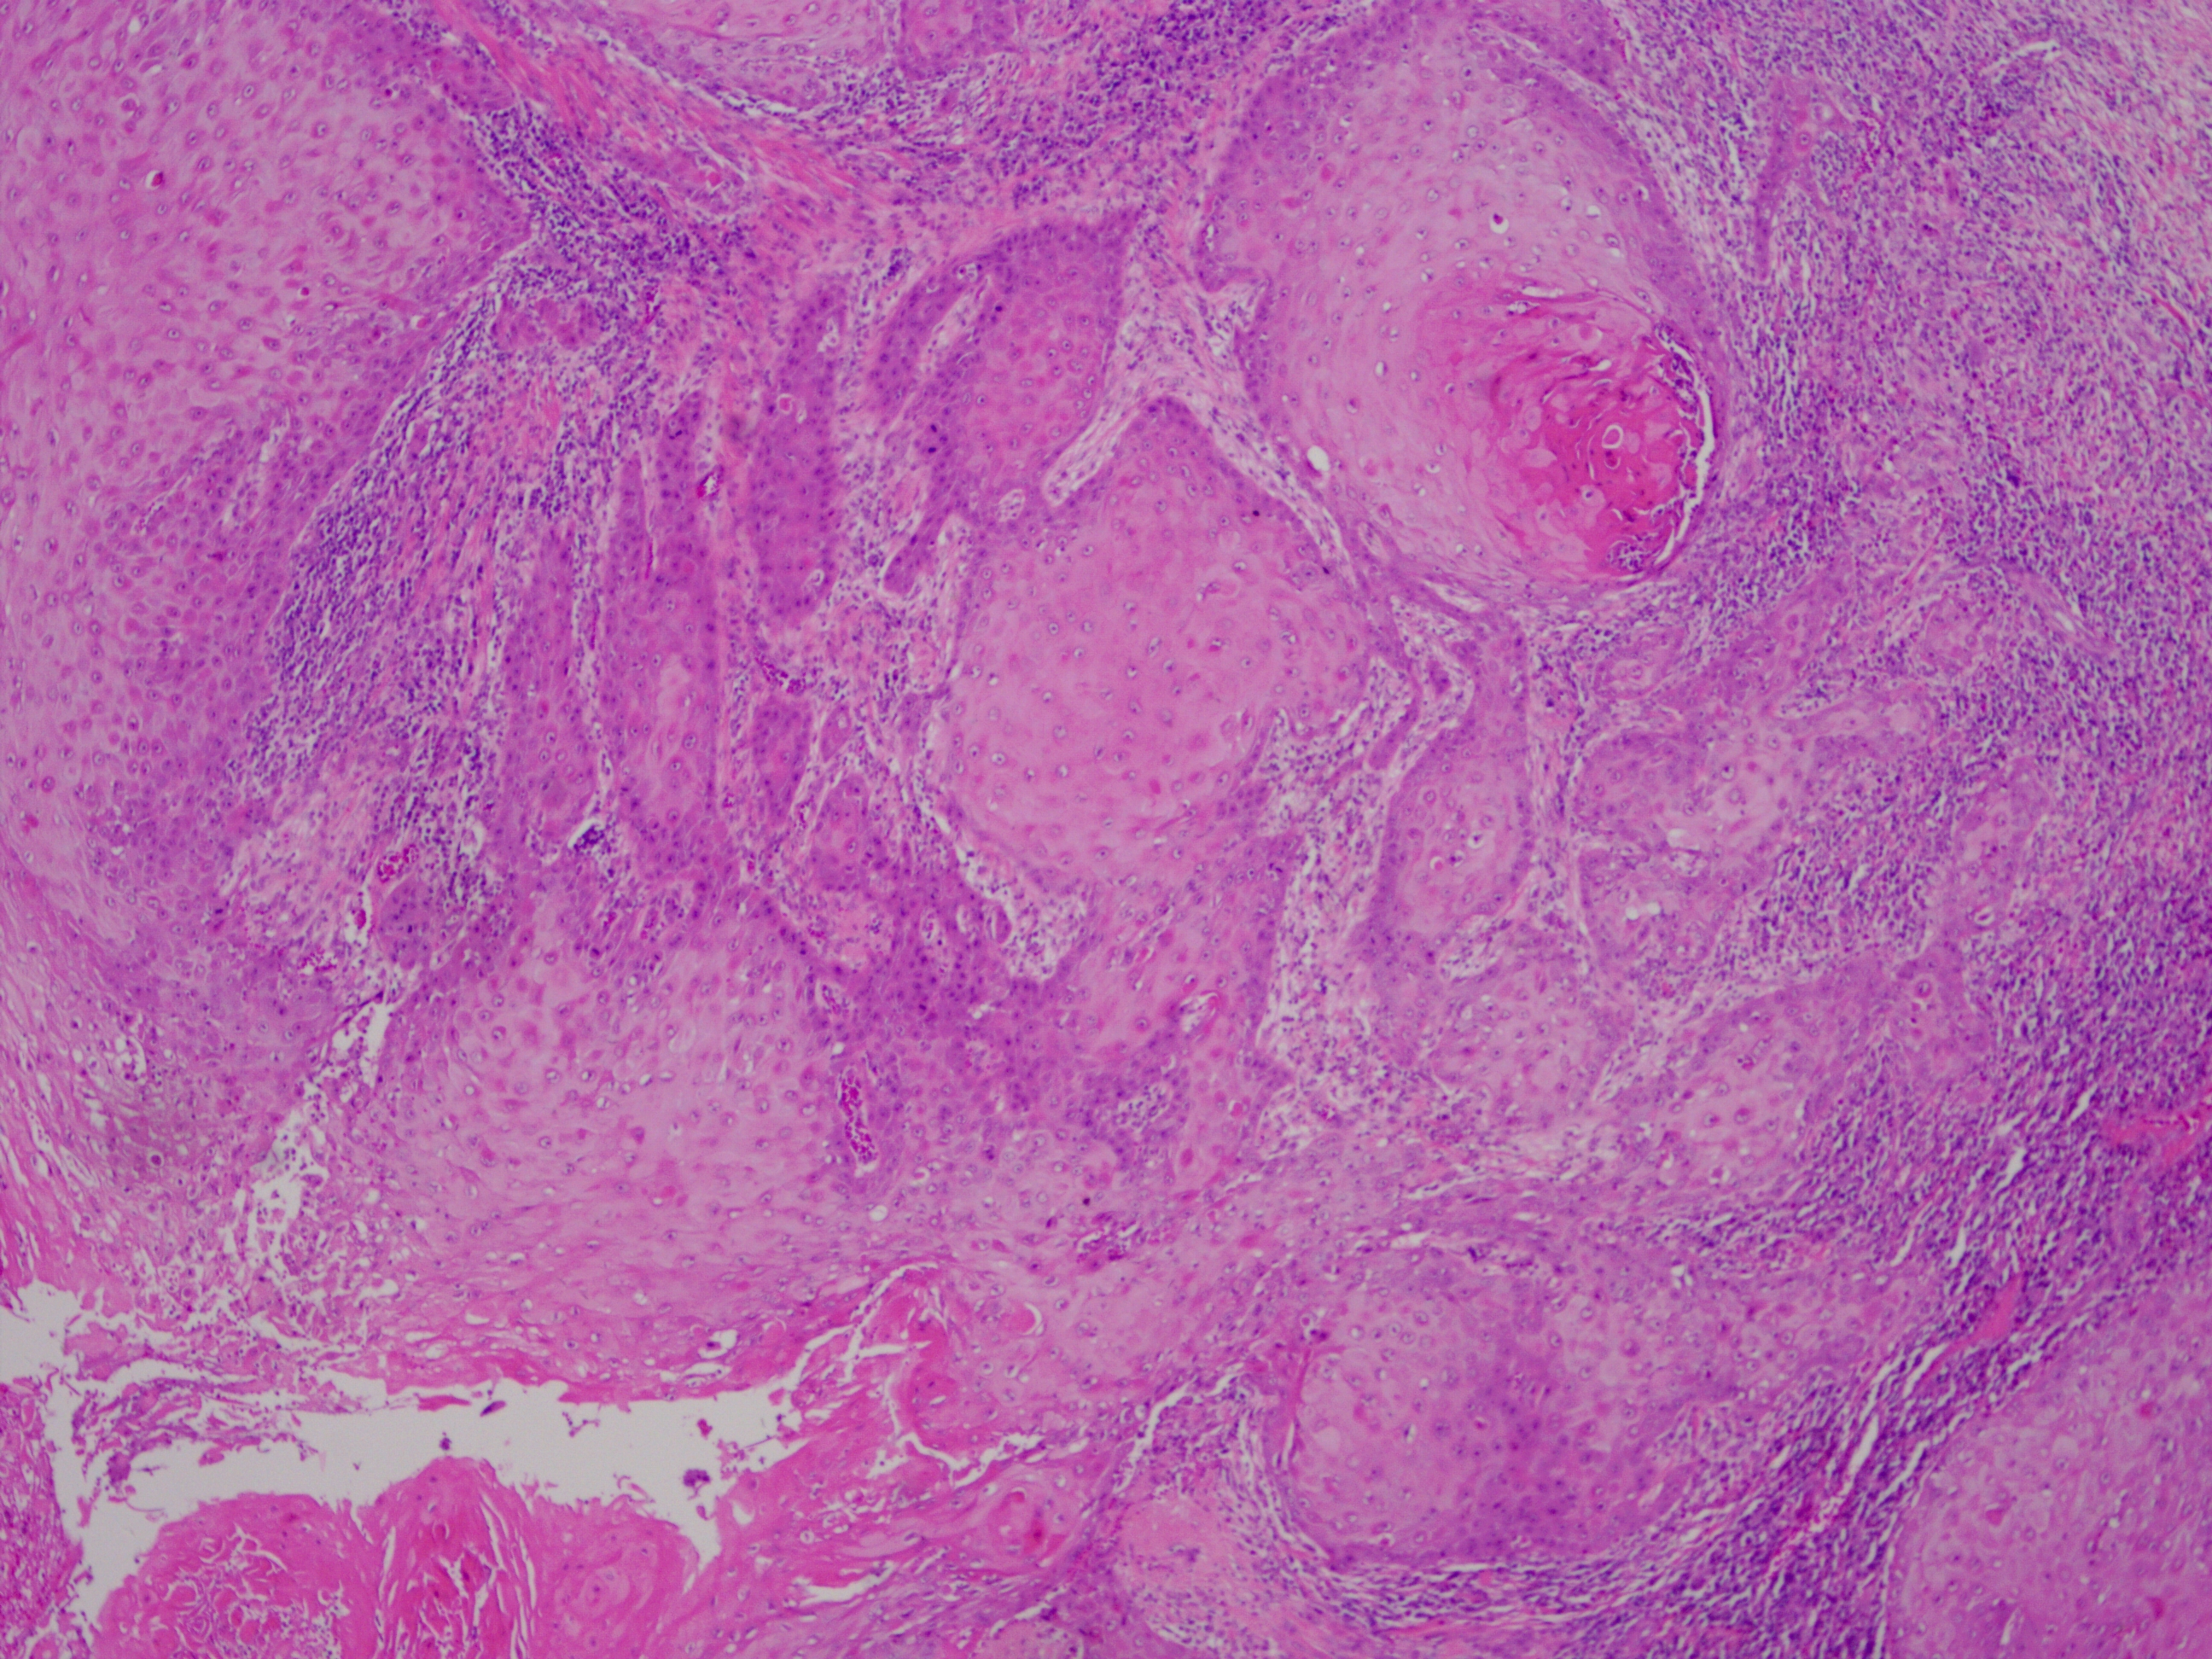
Figure 1. H&E, total magnification 40×.
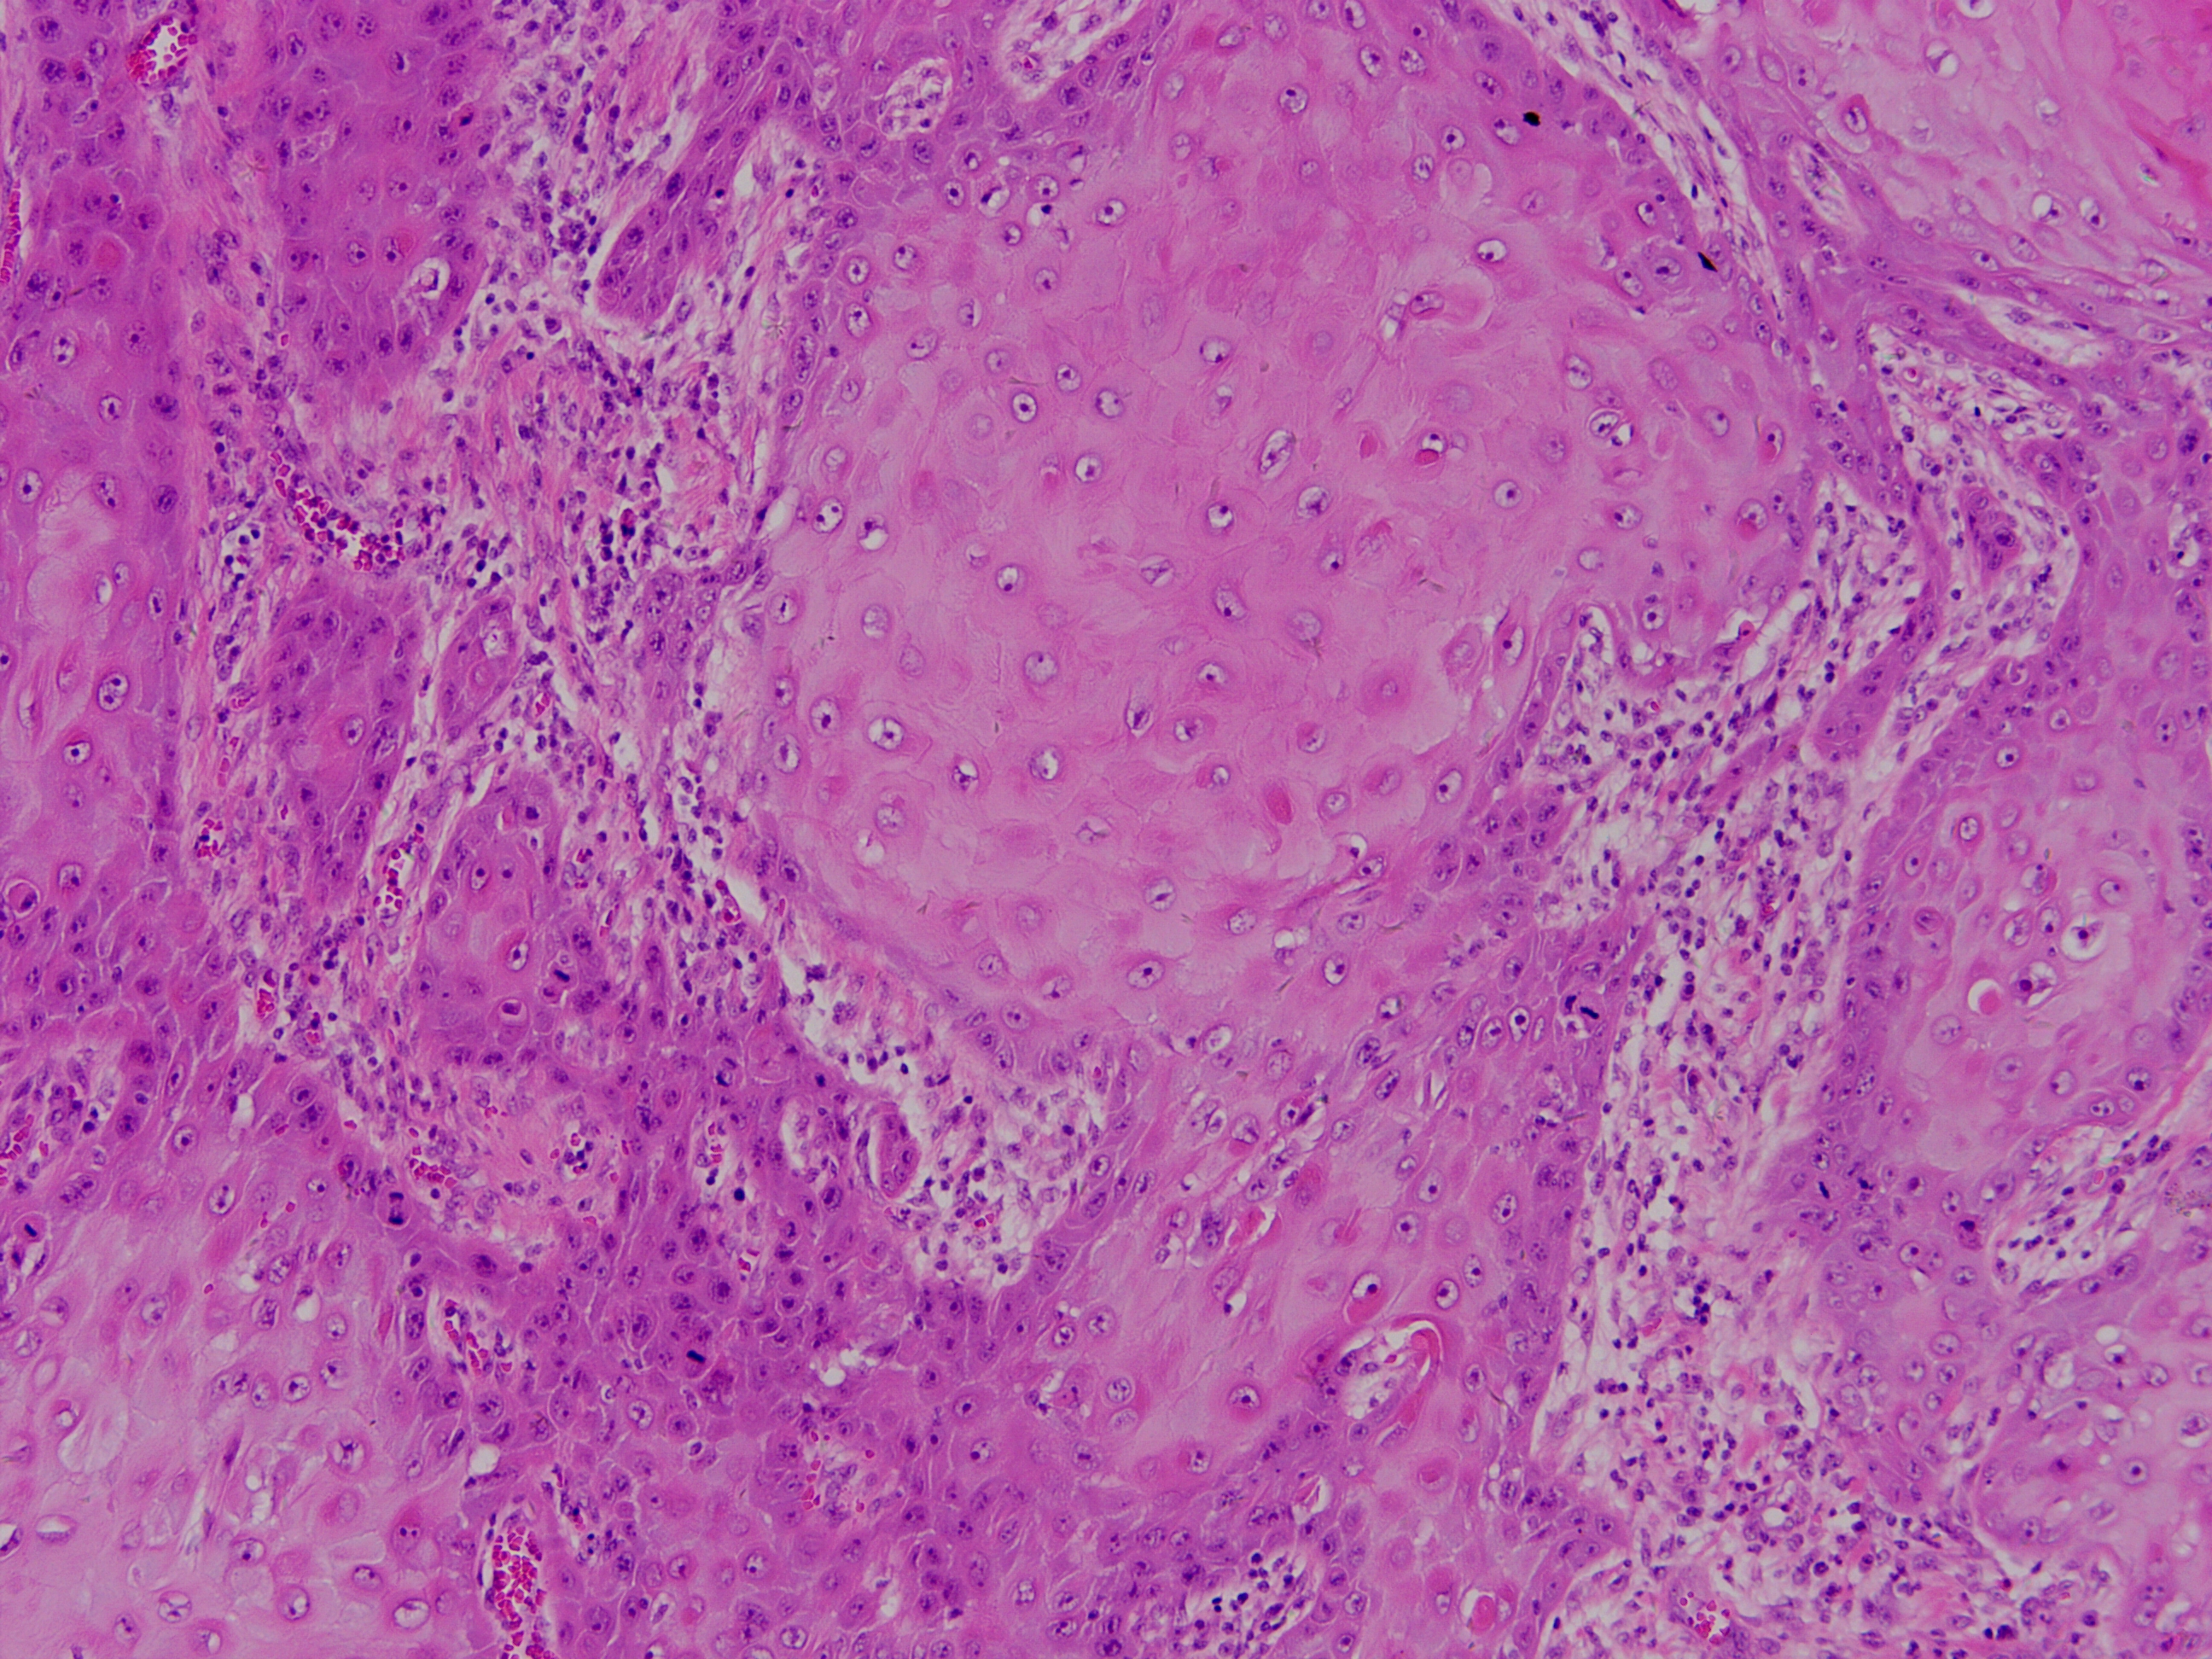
Figure 2. H&E, total magnification 100×.
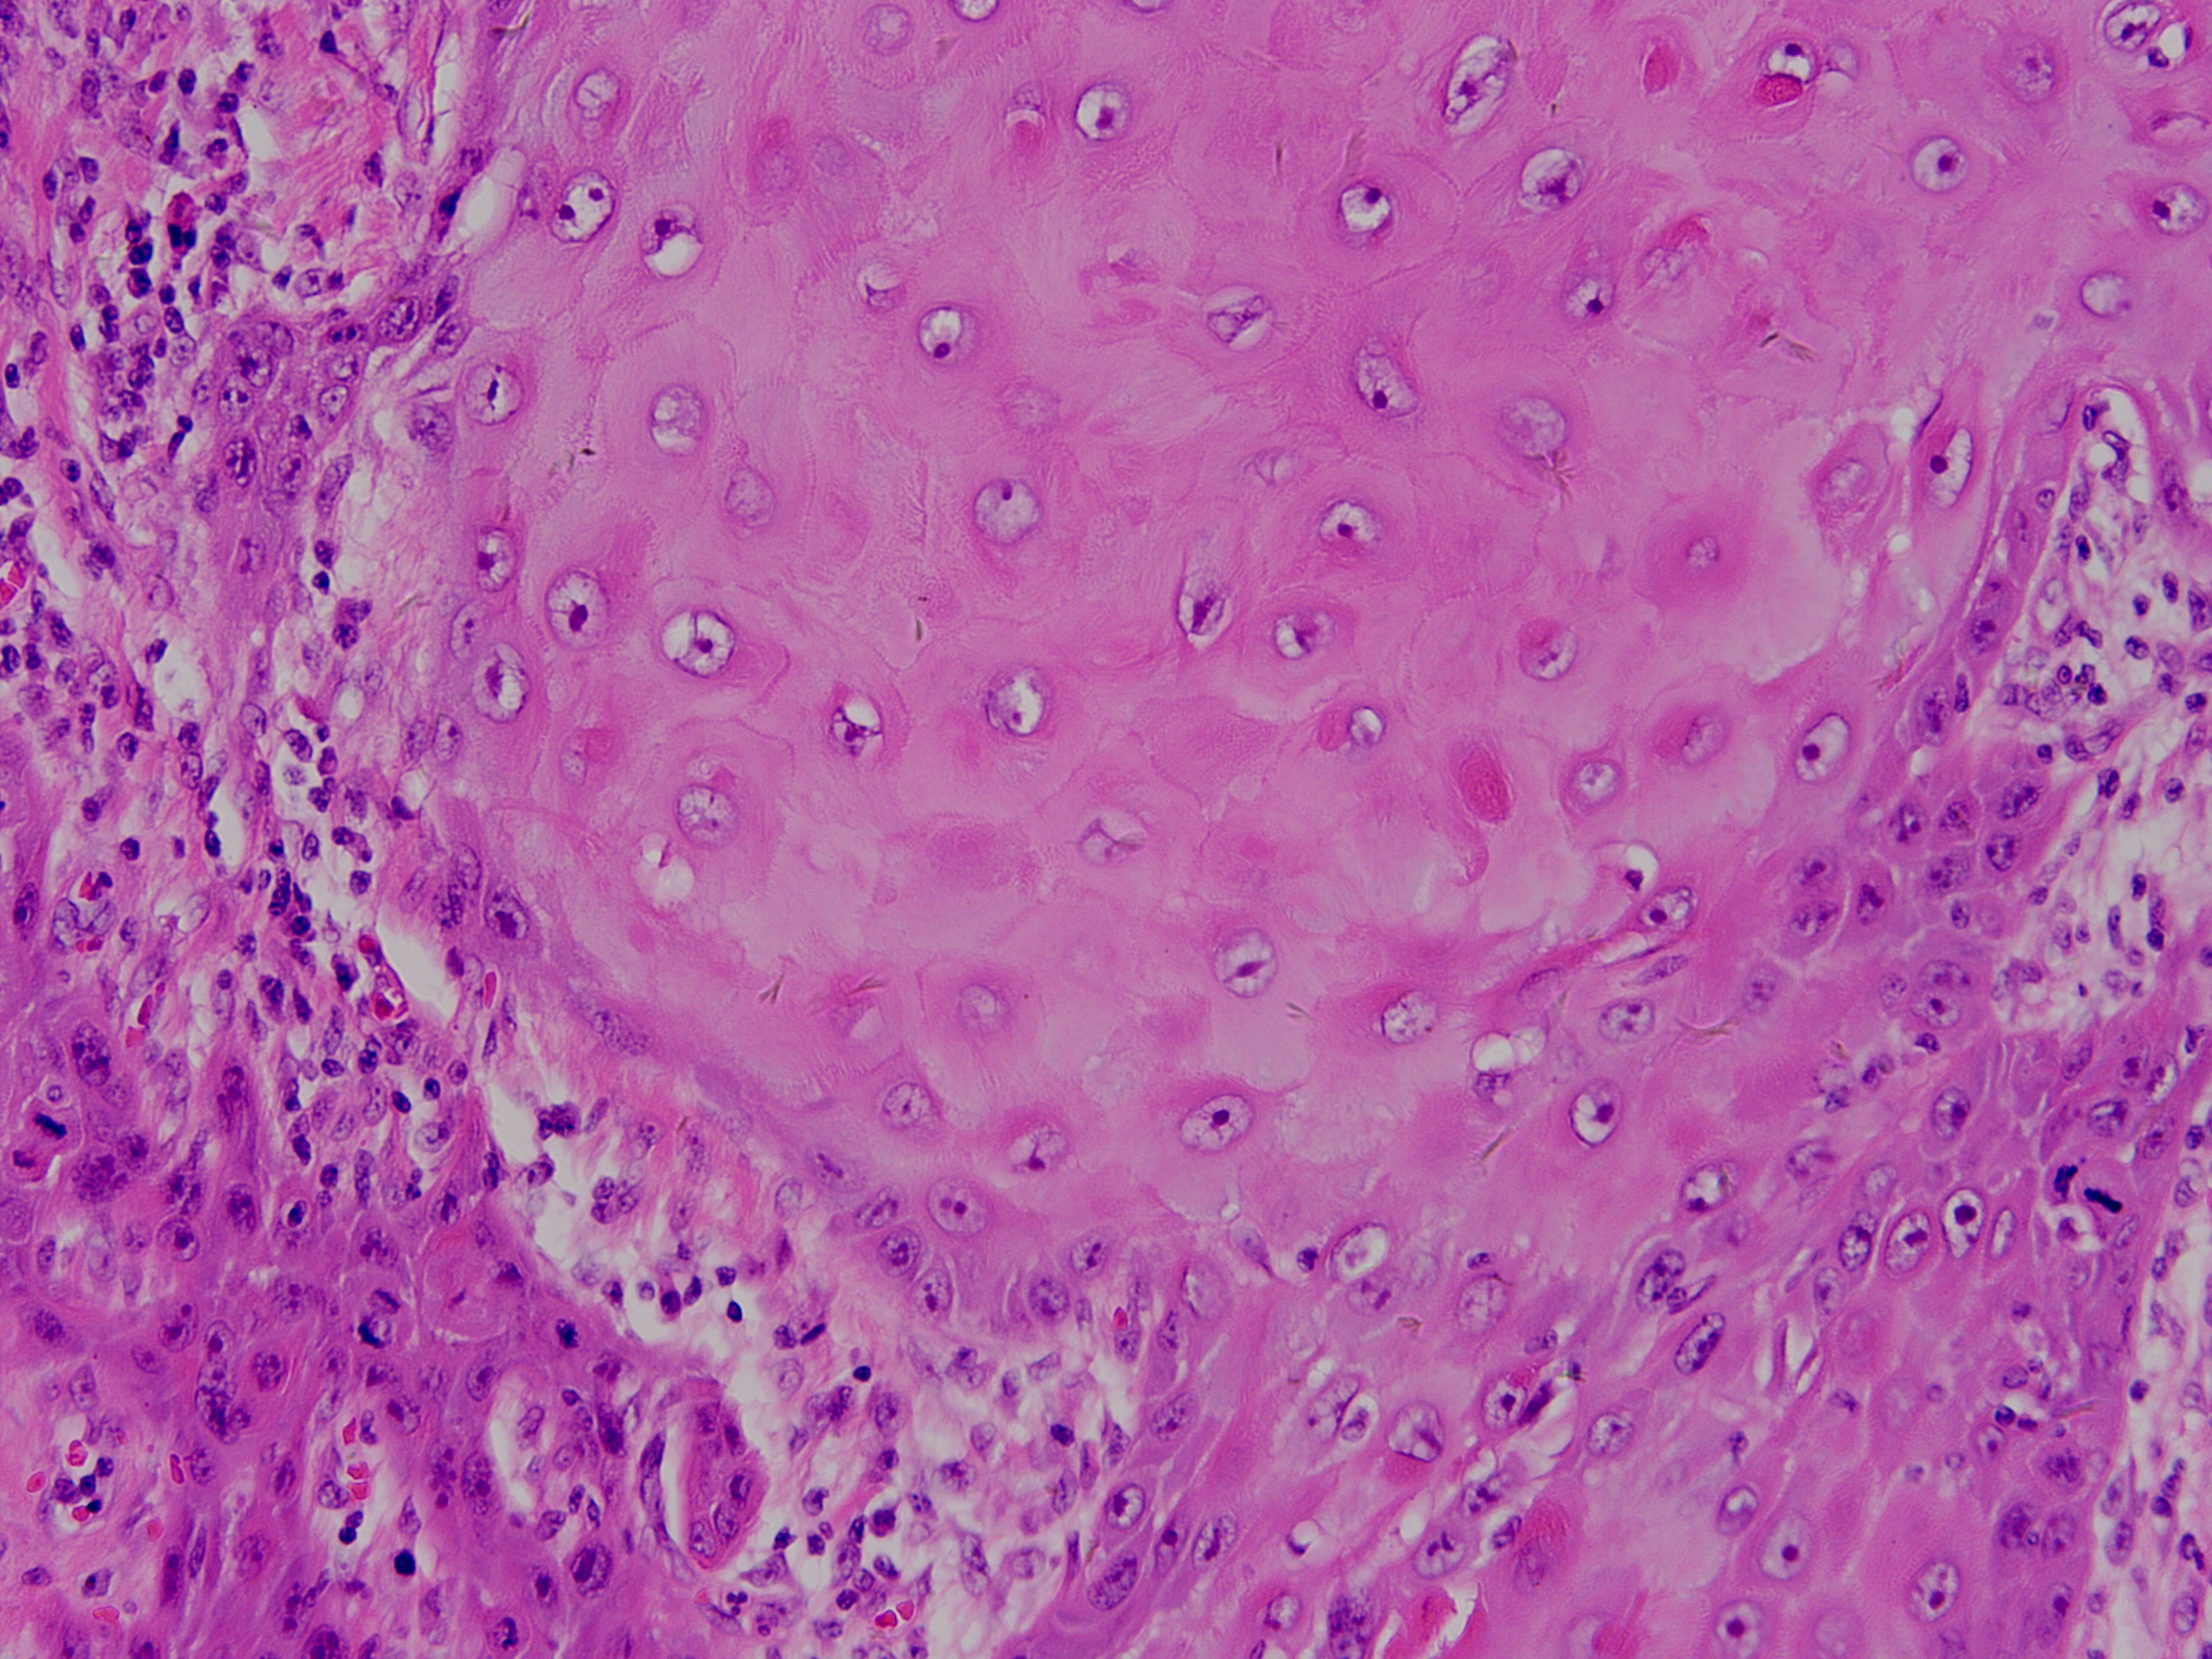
Figure 3. H&E, total magnification 200×.
Formalin-fixed, paraffin-embedded tissue from the gingiva or jaw, stained with H&E; three microscope photos from the tumor core.
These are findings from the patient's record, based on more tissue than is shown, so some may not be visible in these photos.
{
  "diagnosis": "squamous cell carcinoma",
  "differentiation": "well differentiated",
  "recorded_in_chart": {
    "vascular_invasion": false,
    "perineural_invasion": false,
    "lymph_node_metastasis": false,
    "resection_margin": "negative"
  }
}